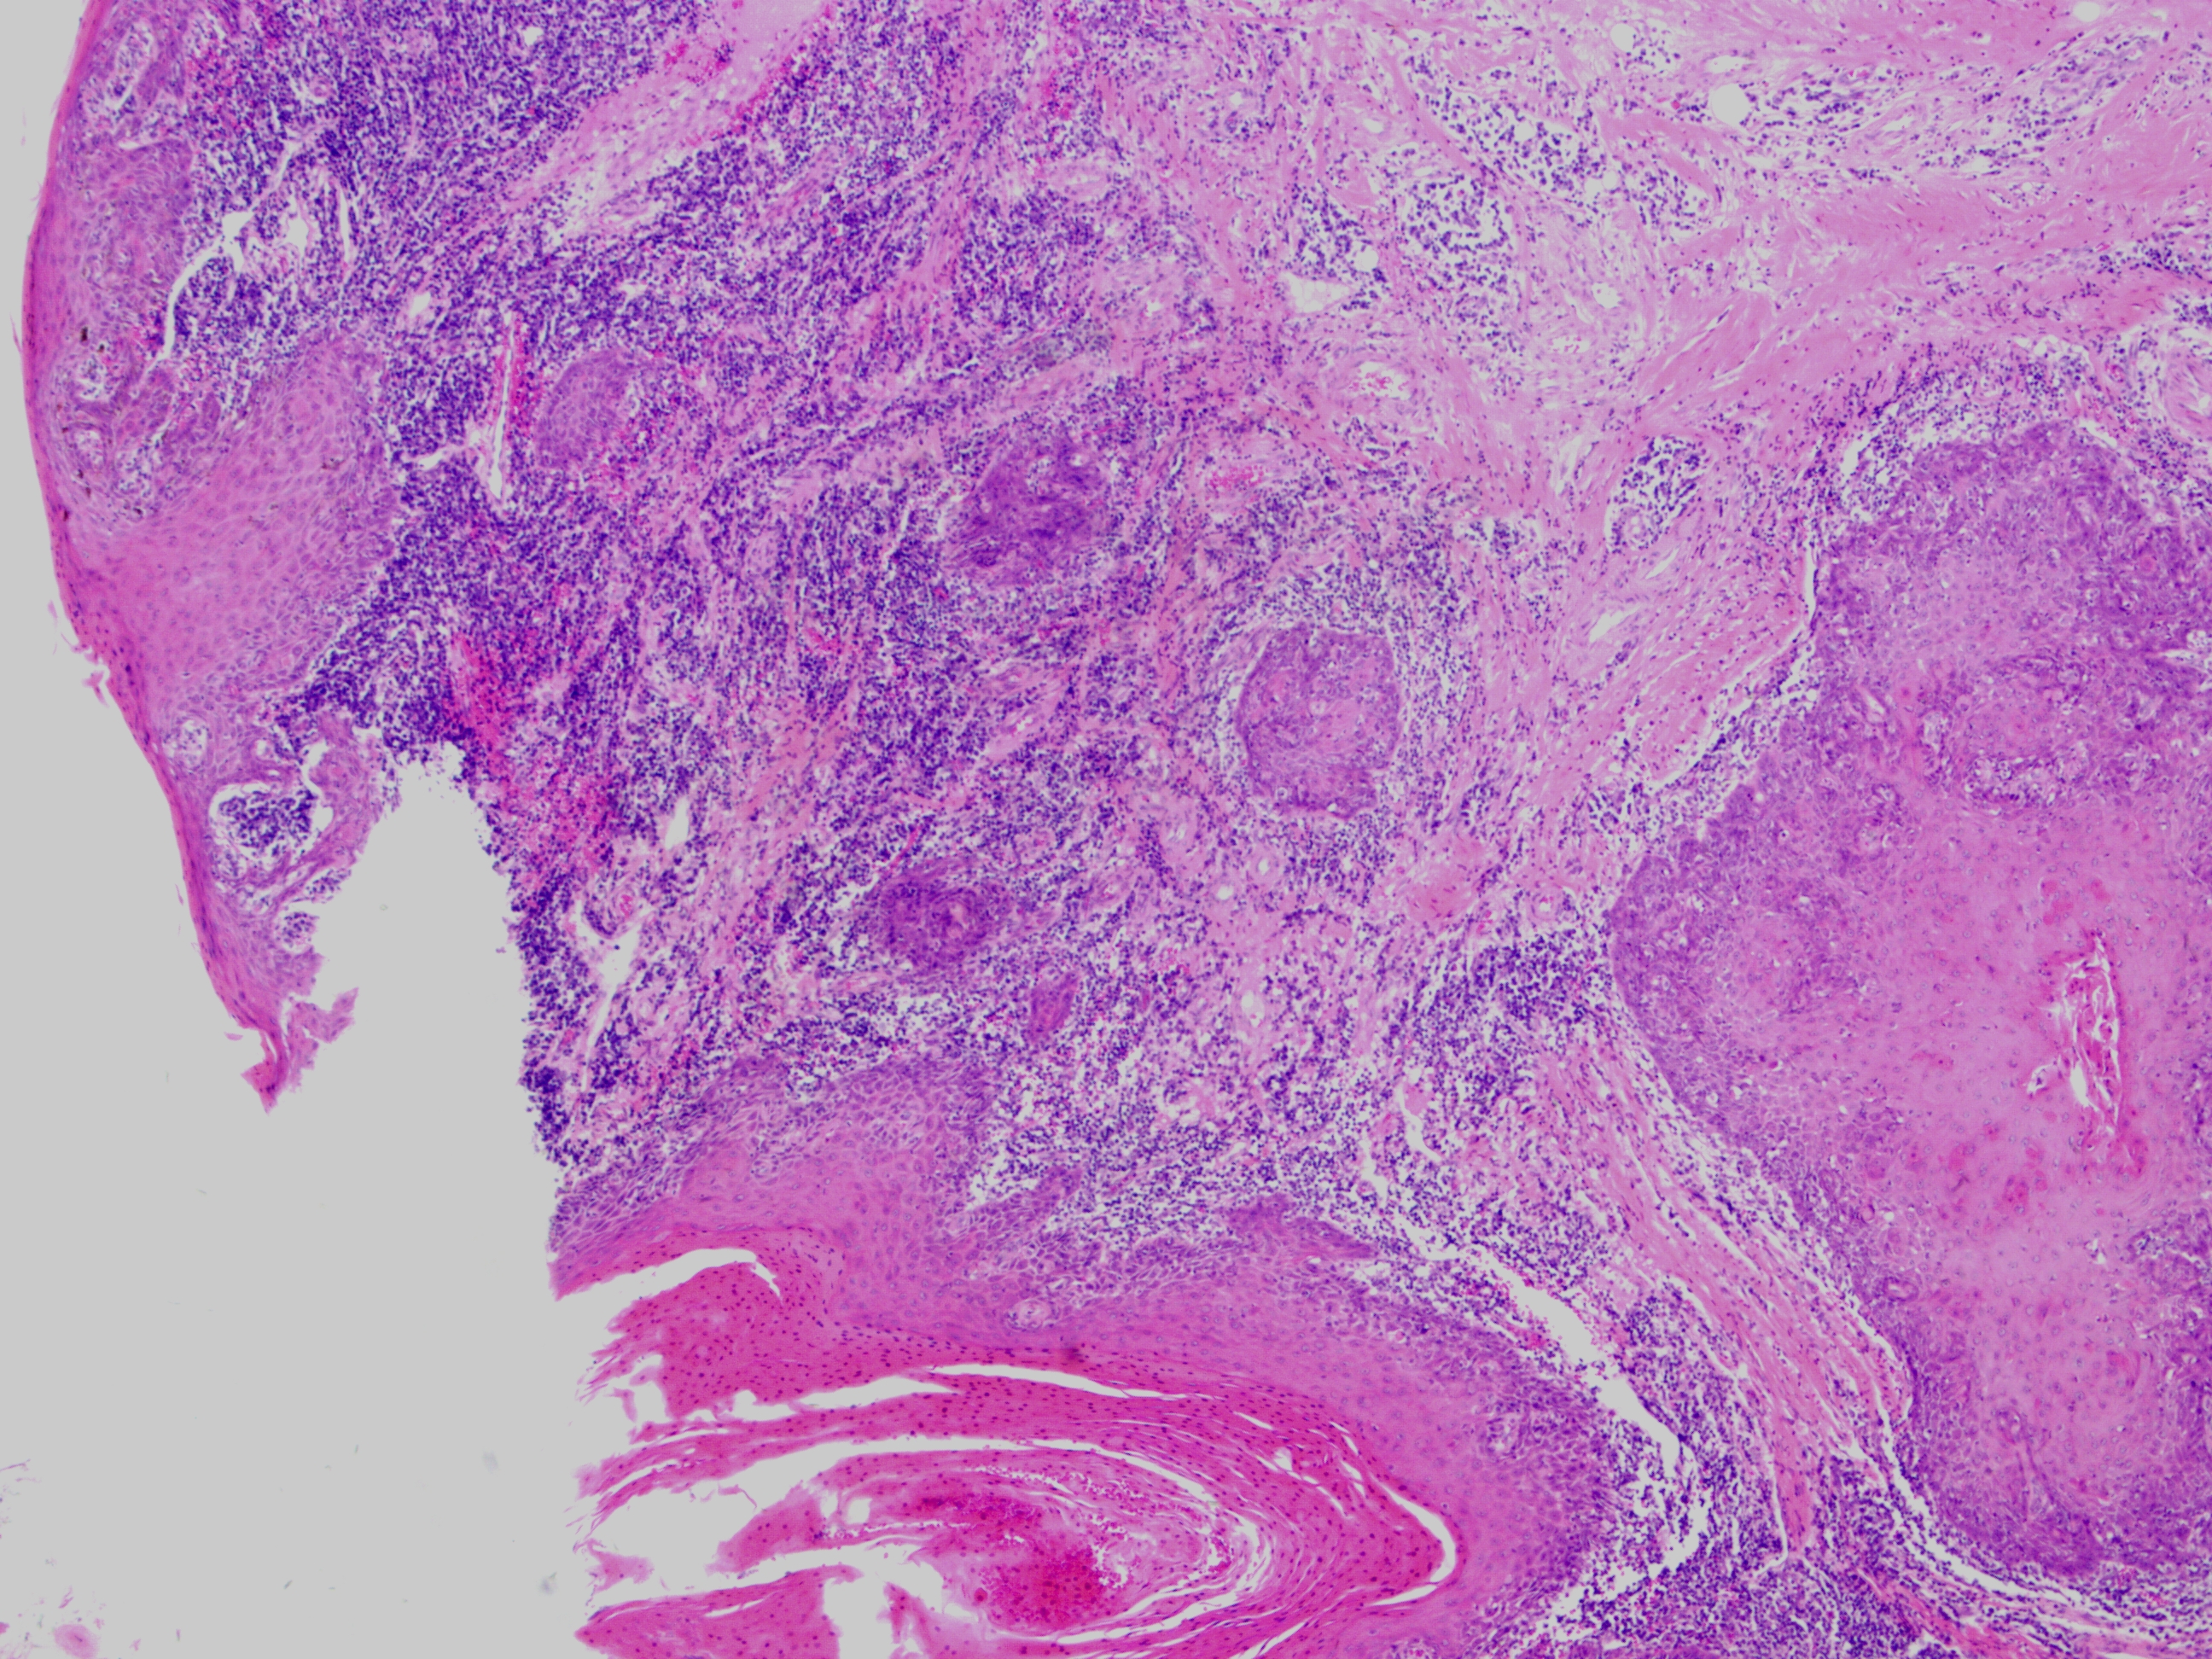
Figure 1. H&E, 4x objective.
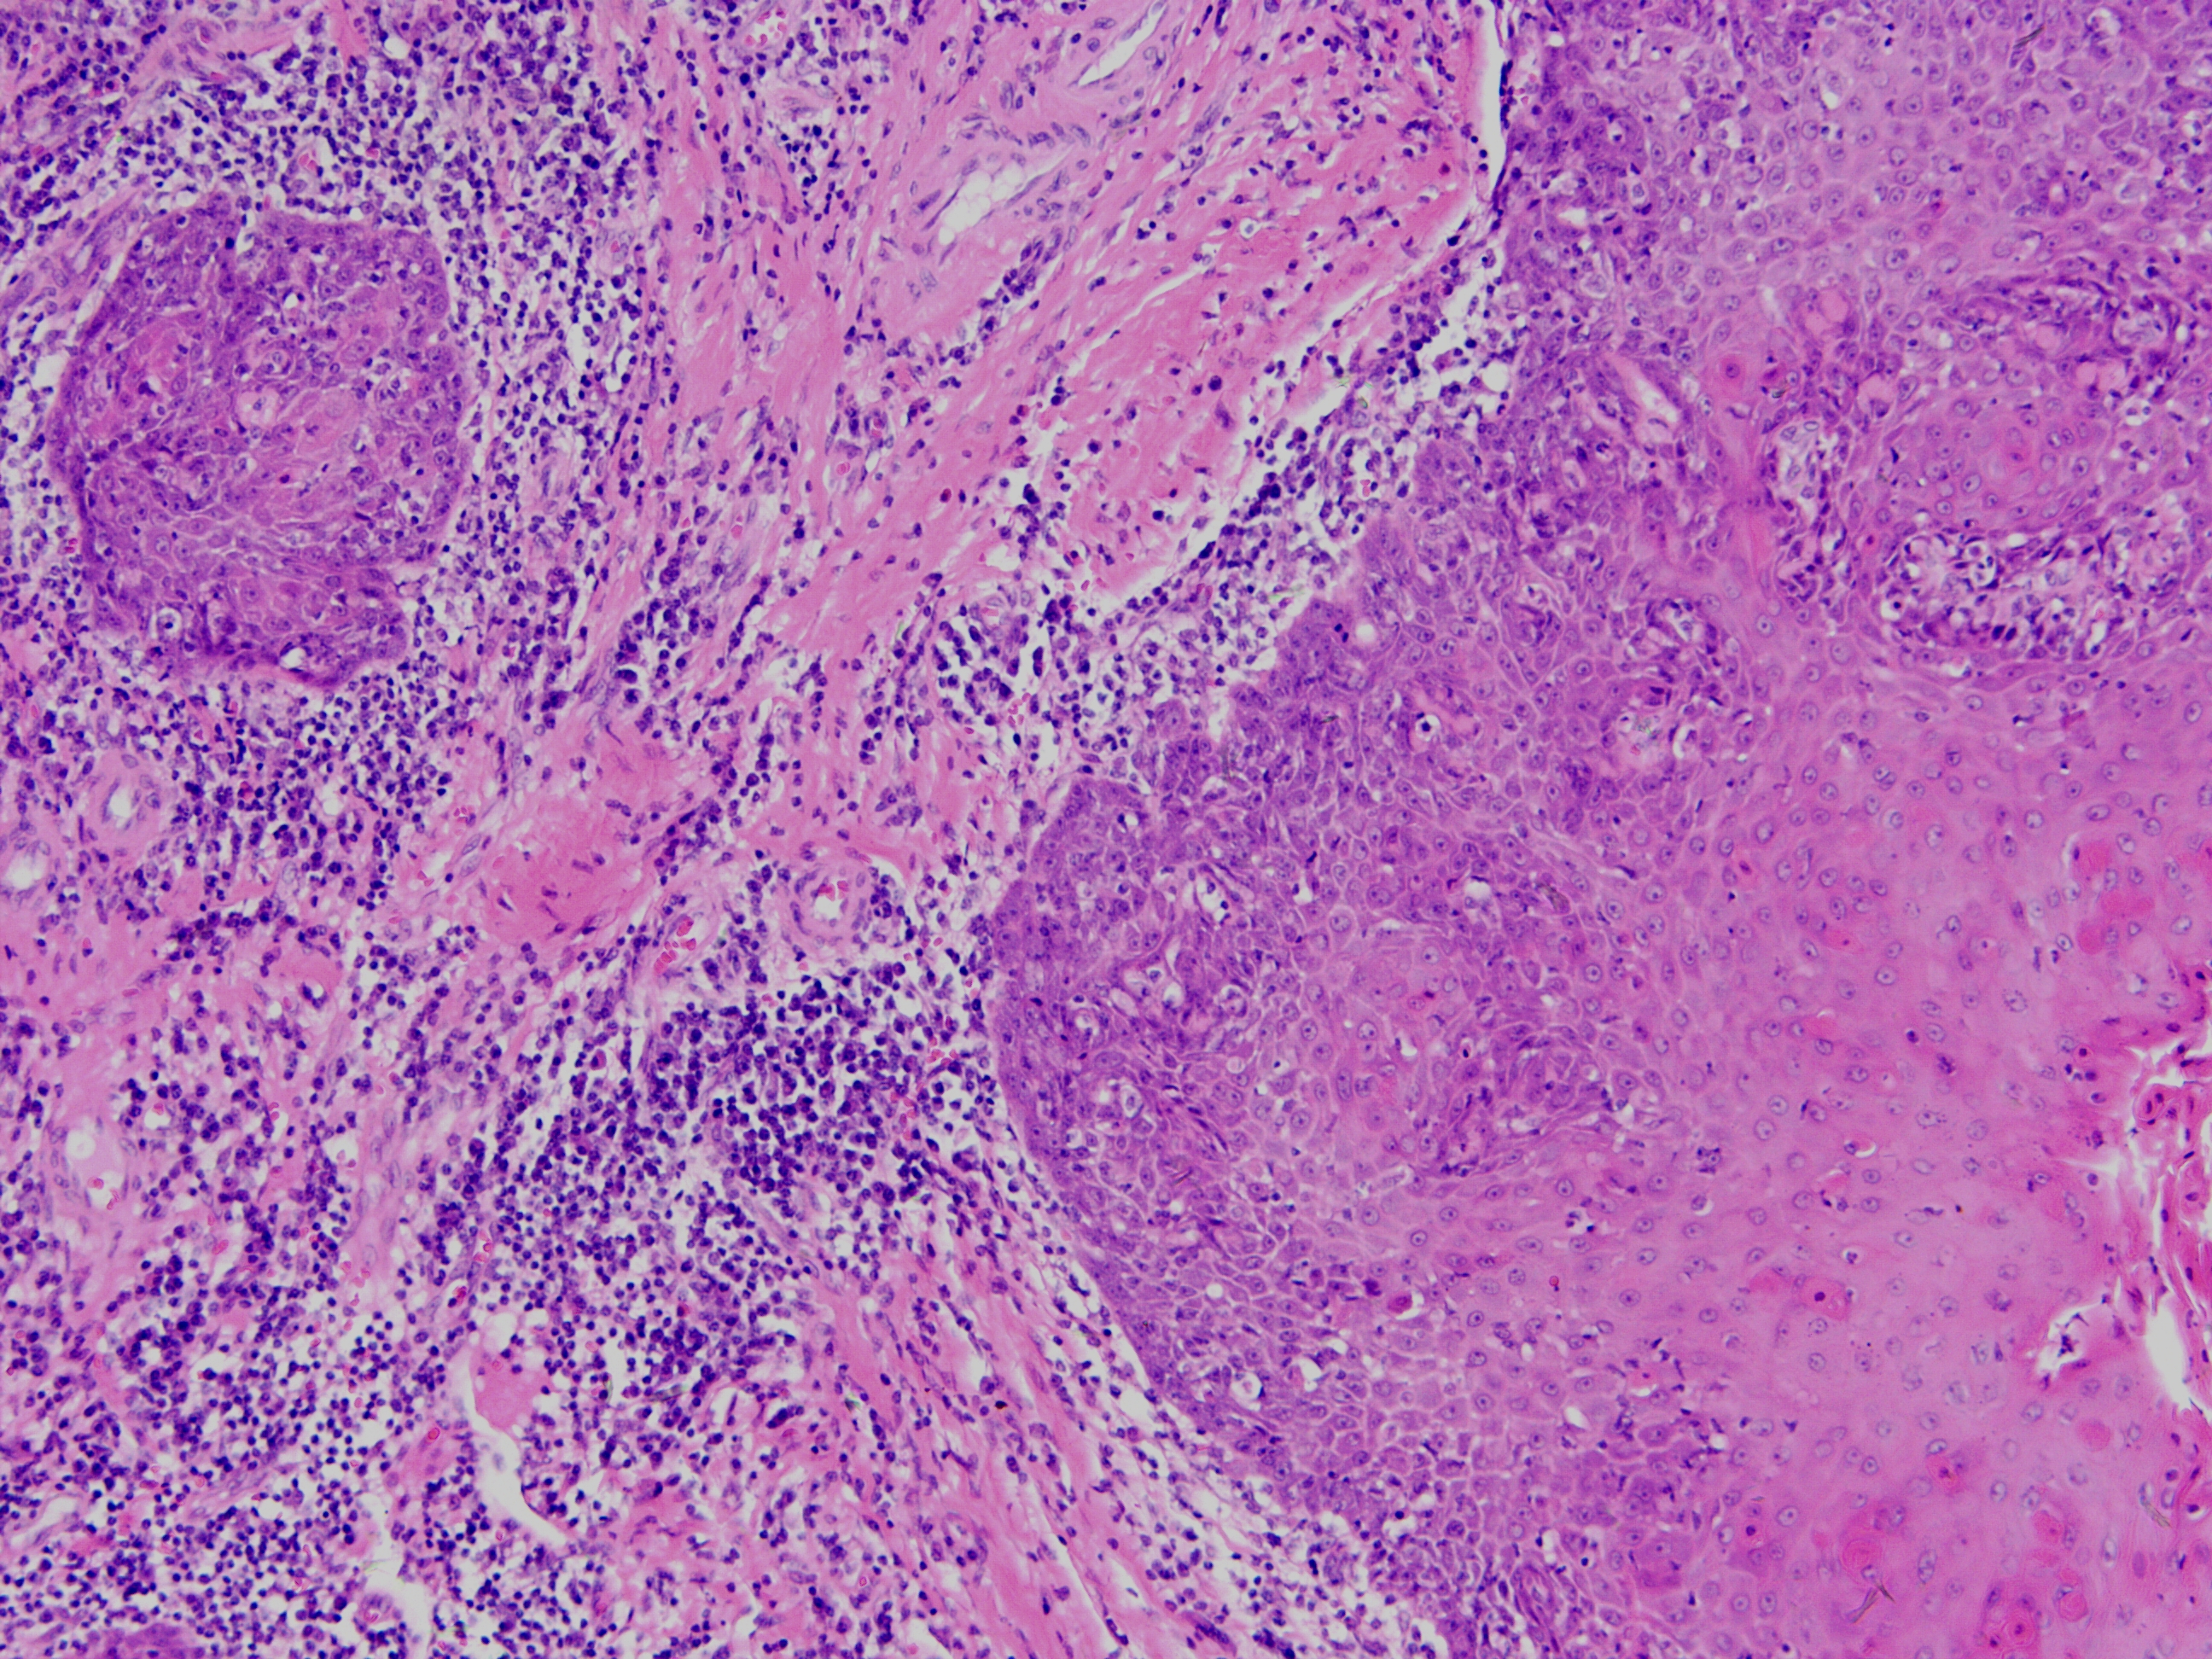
Figure 2. H&E, 10x objective.
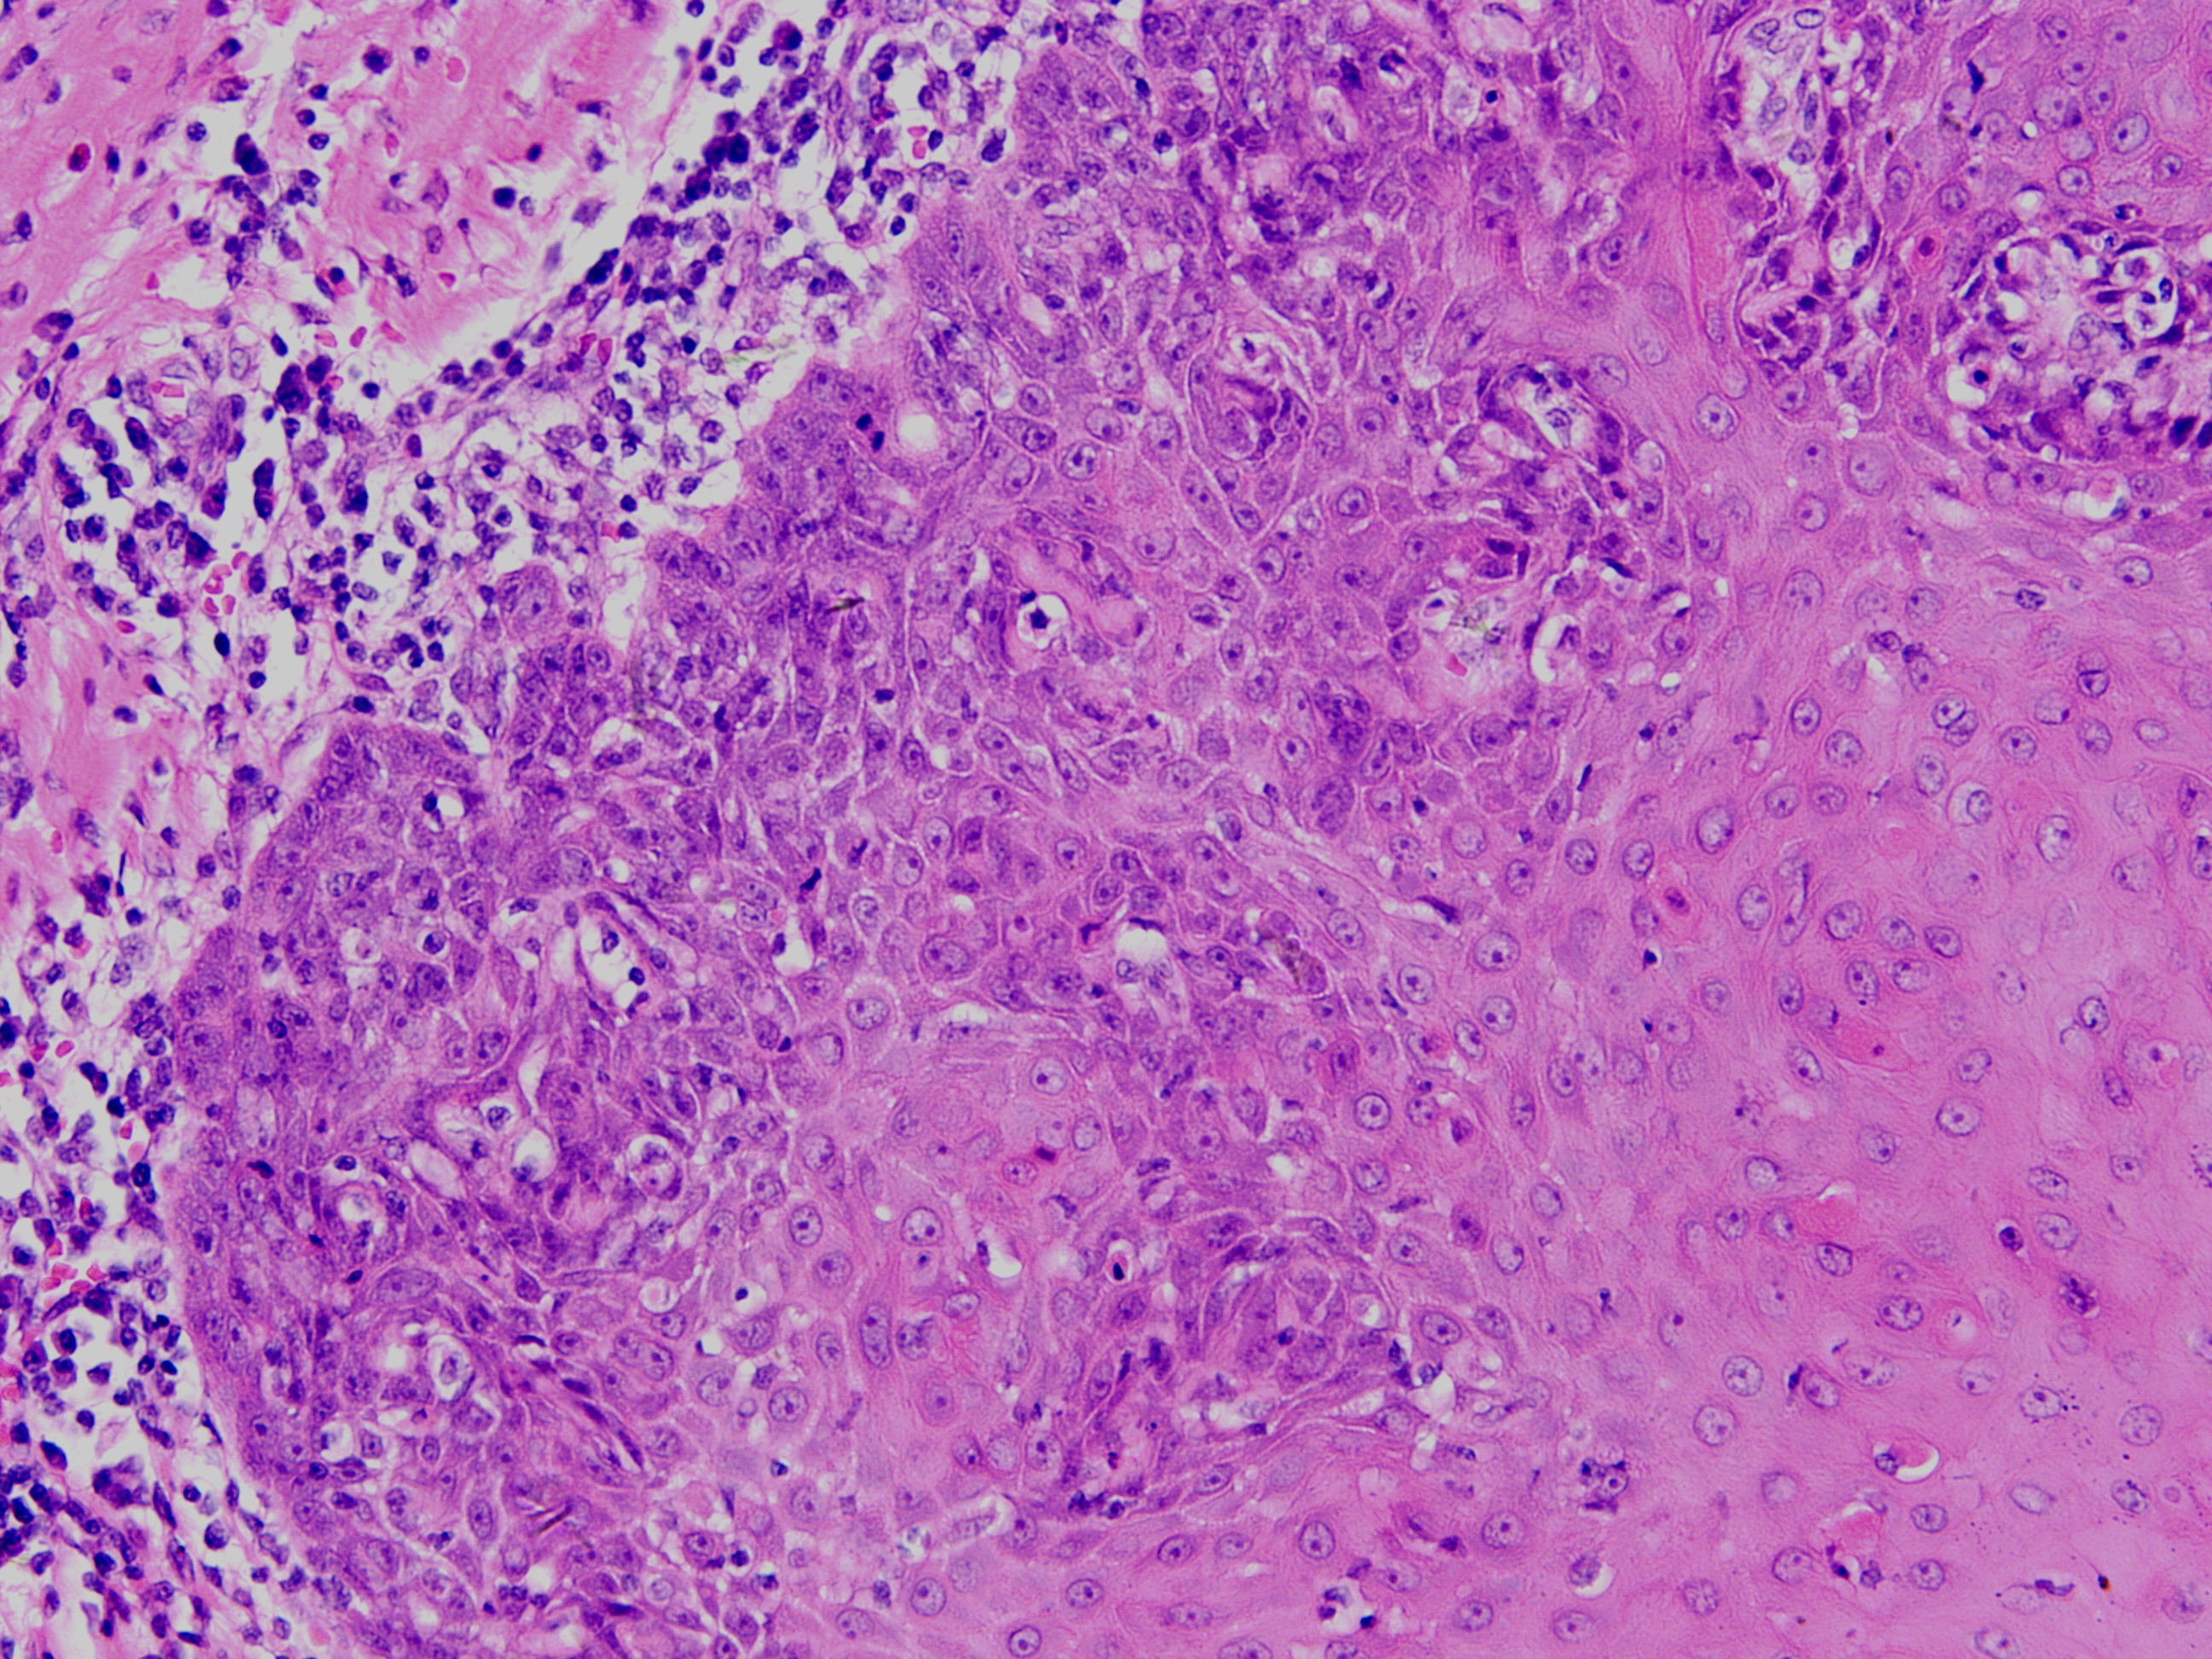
Figure 3. H&E, 20x objective.
Light microscopy, hematoxylin and eosin stain, tissue from the gingiva or jaw. In view is the lesion.
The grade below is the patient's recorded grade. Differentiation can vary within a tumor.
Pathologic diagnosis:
Moderately differentiated oral squamous cell carcinoma.